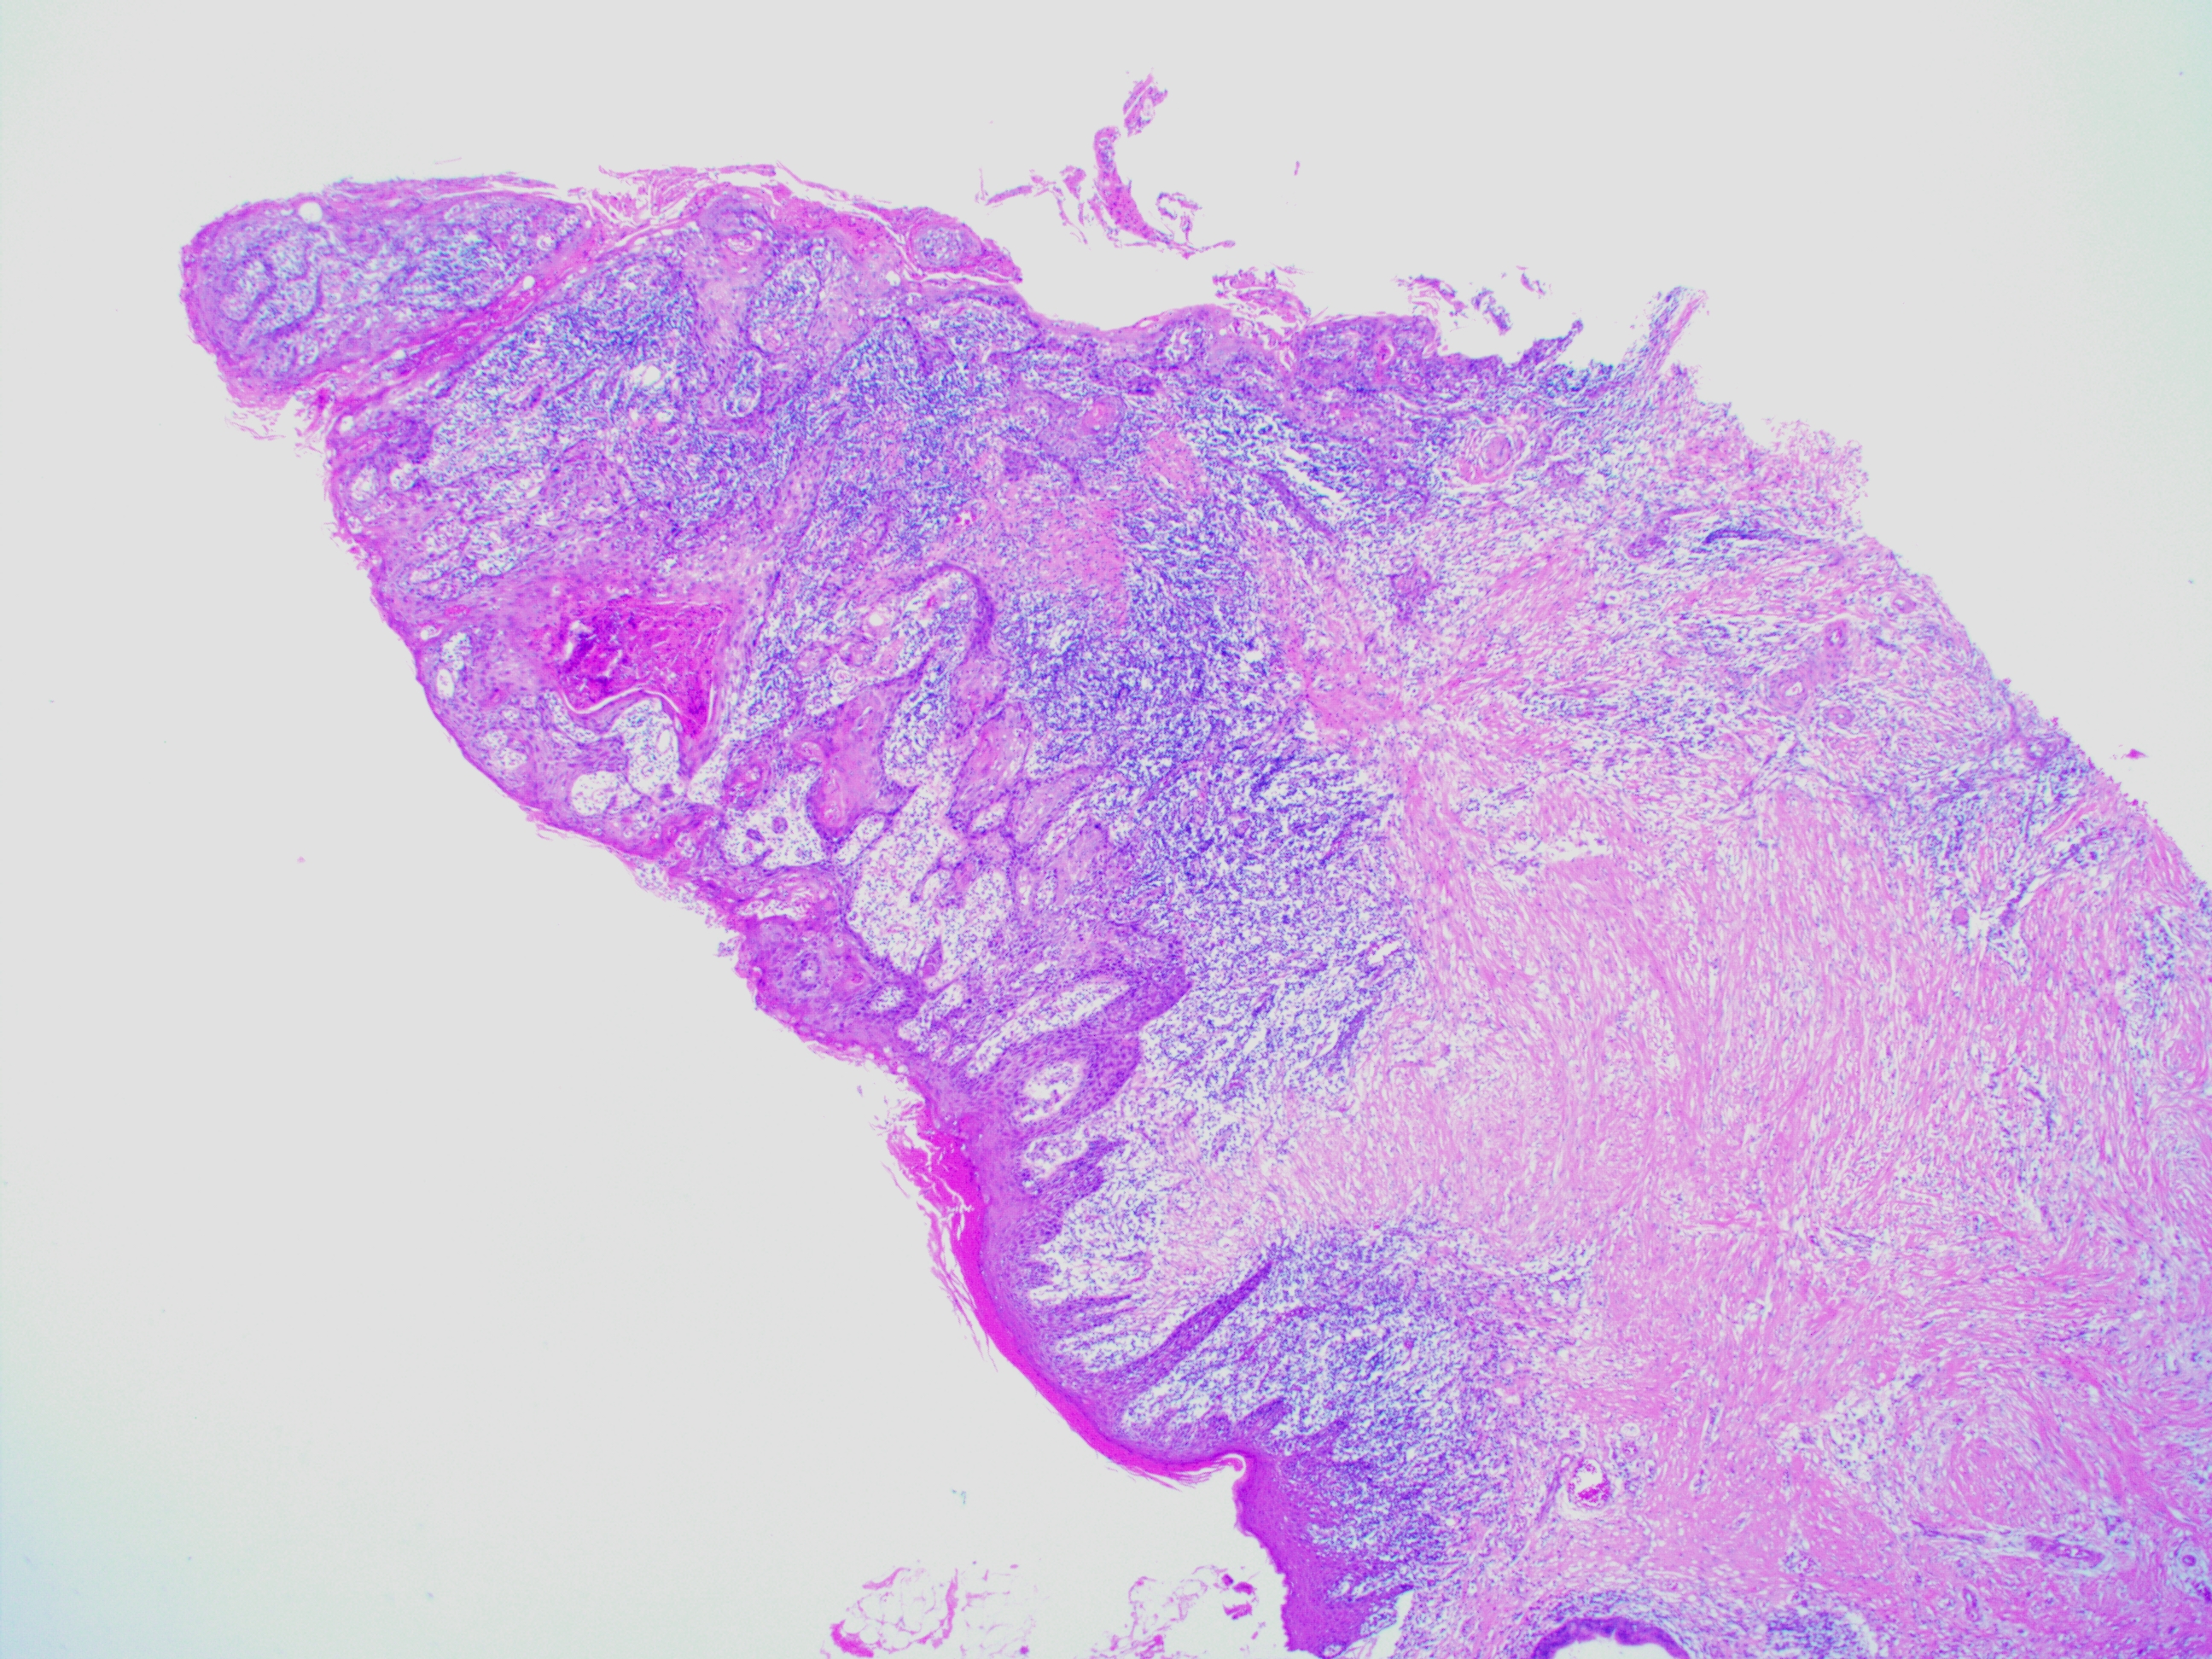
Image 1: H&E stain, total magnification 20×.
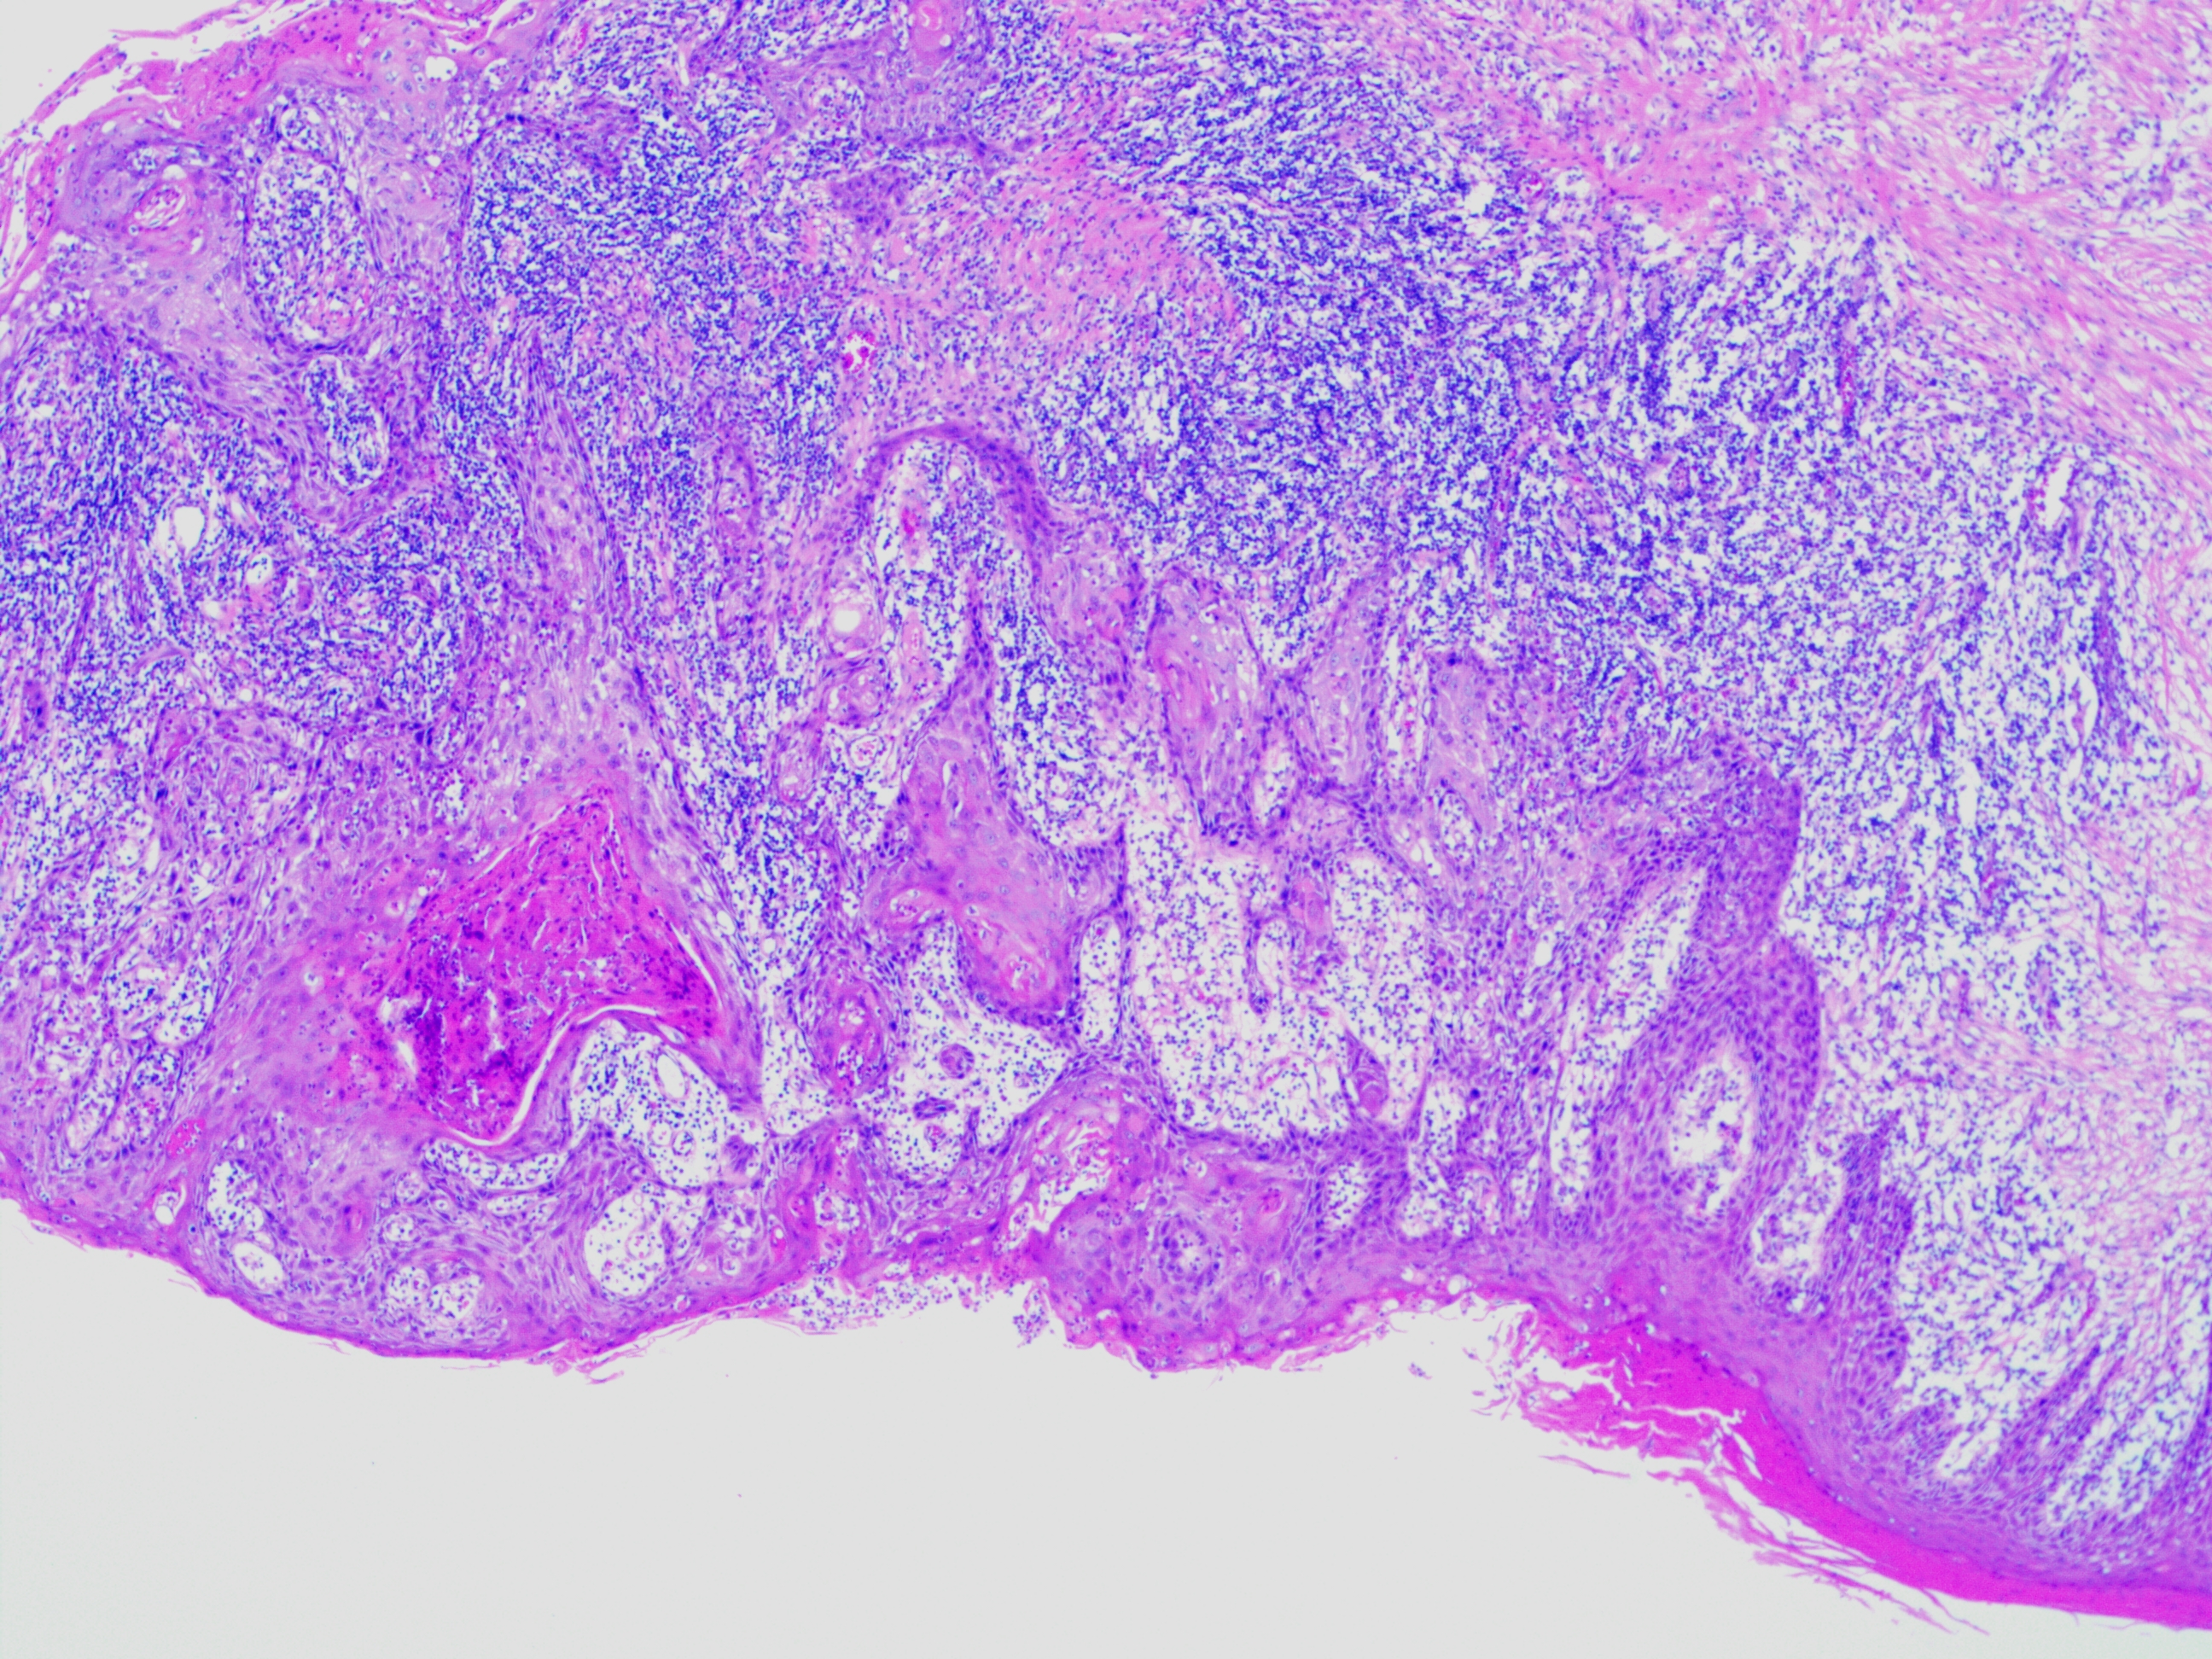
Image 2: H&E stain, total magnification 40×.
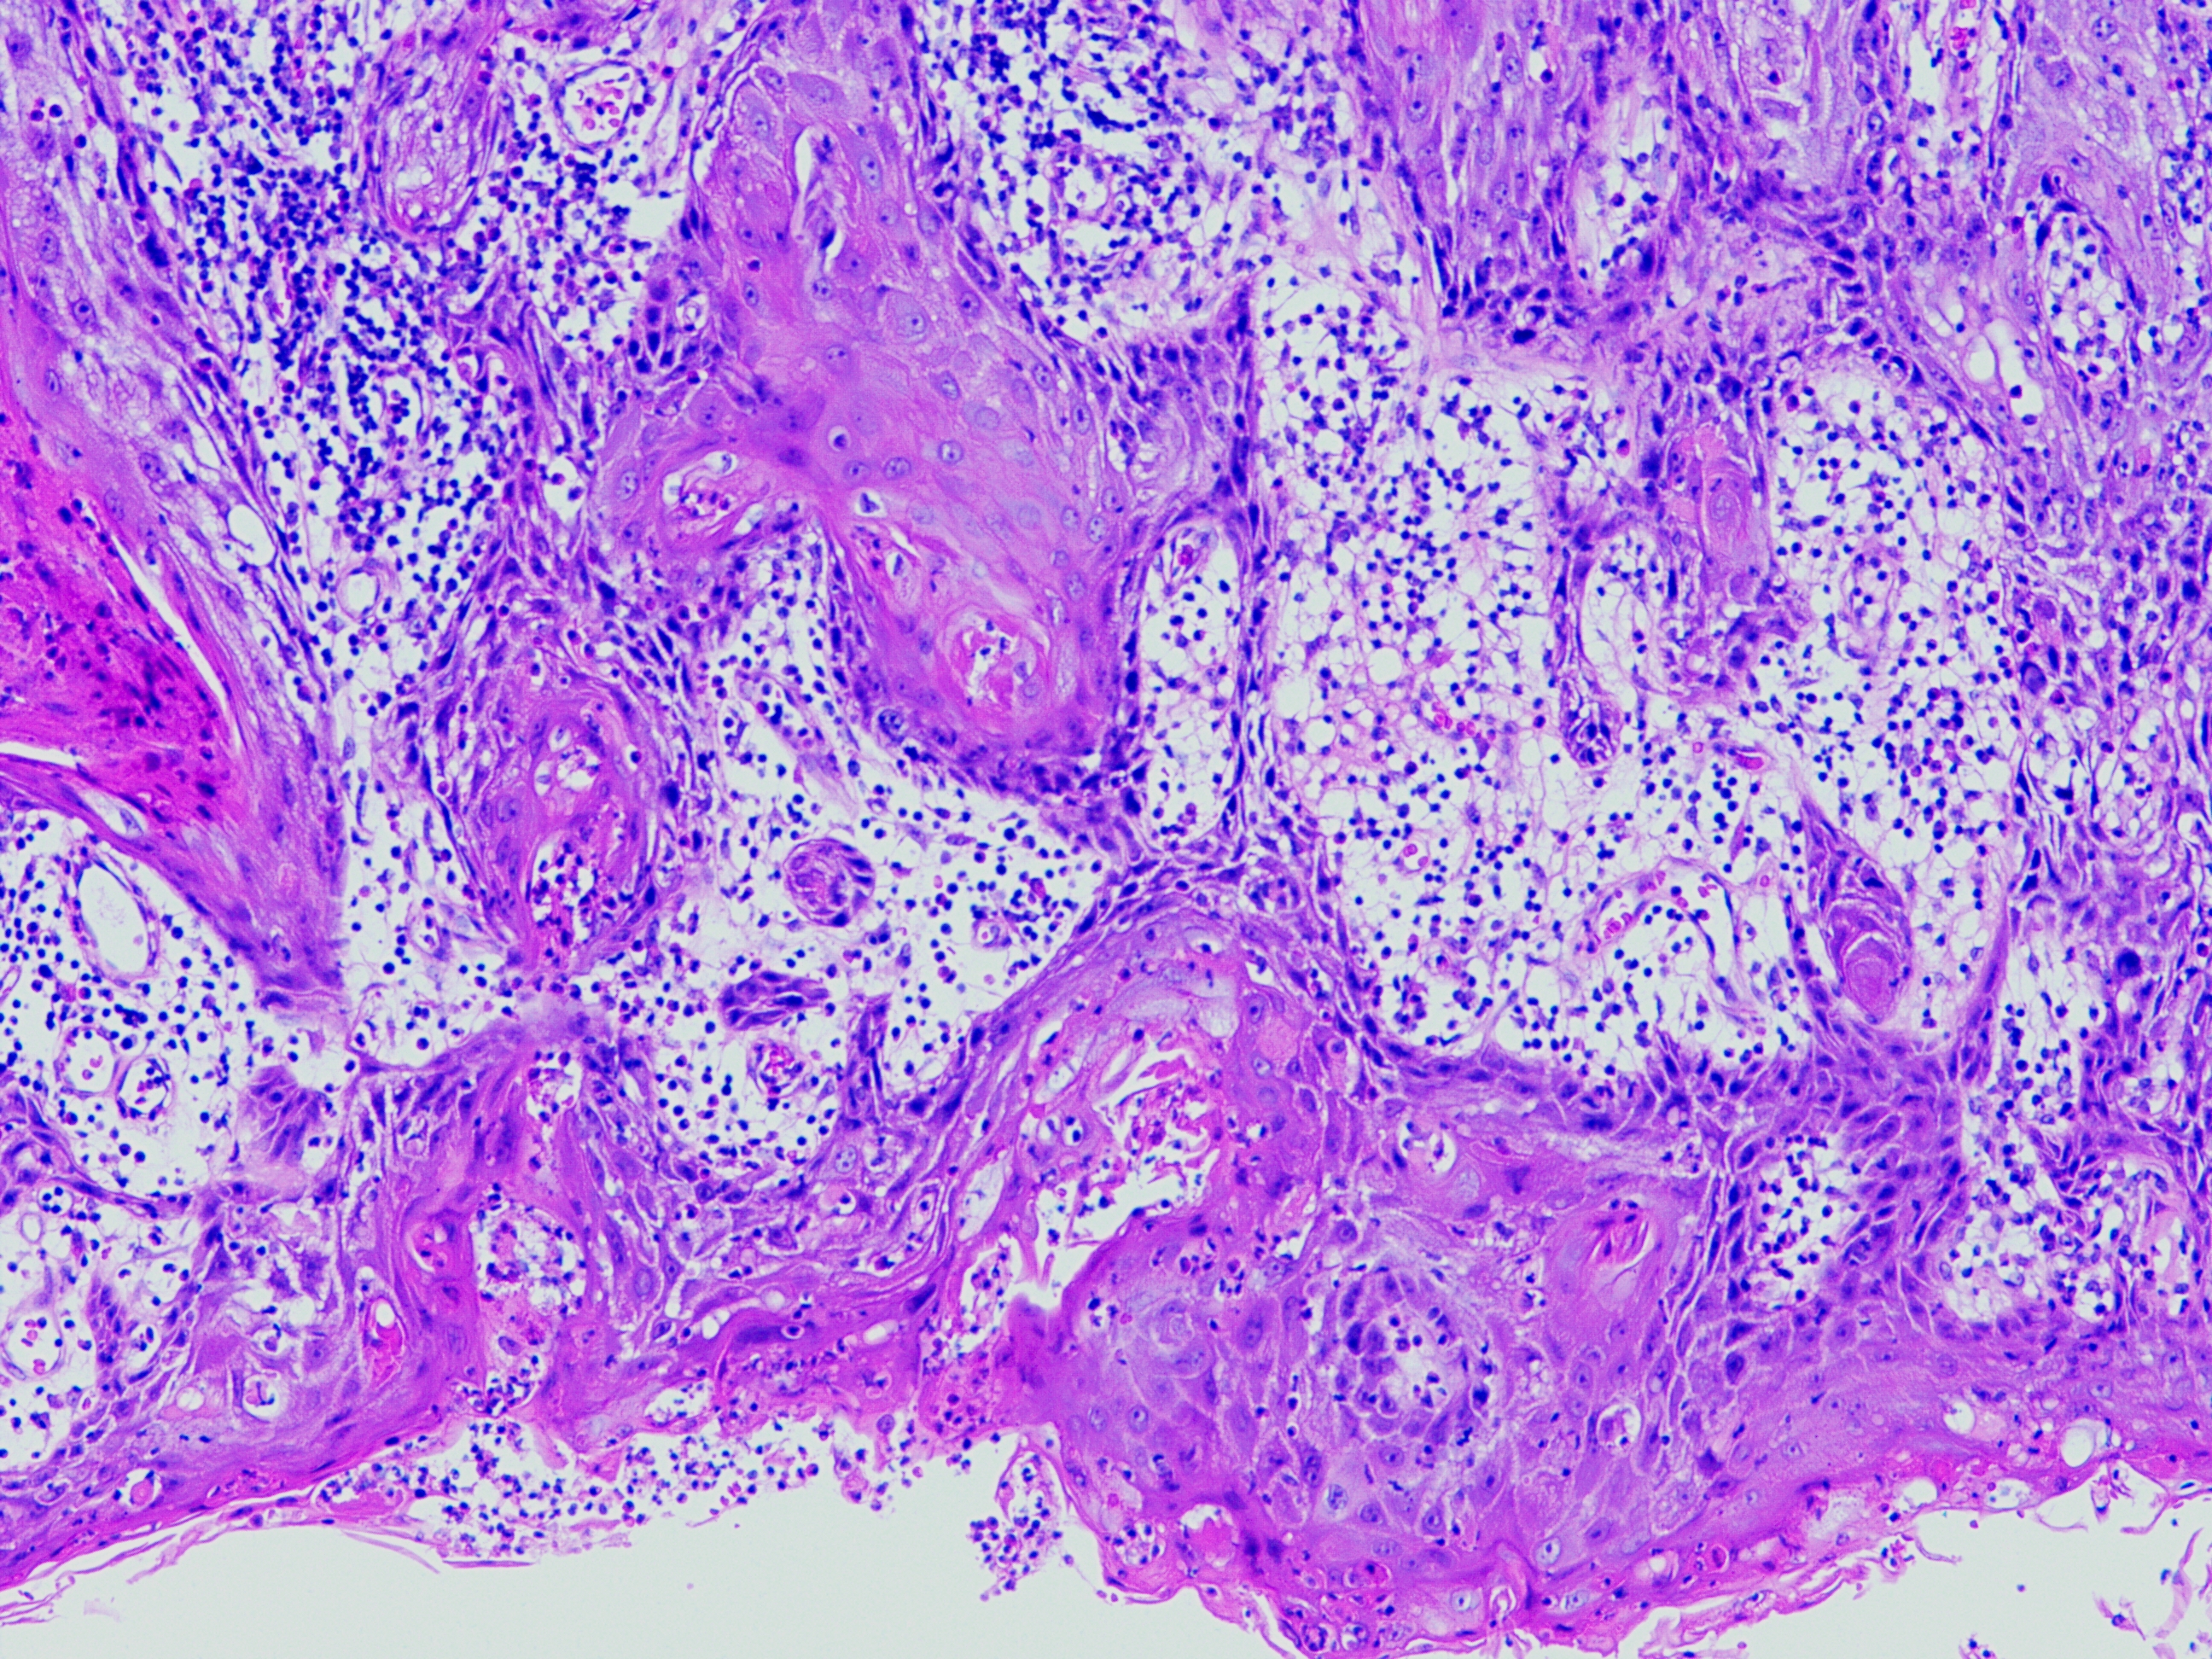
Image 3: H&E stain, total magnification 100×.
Formalin-fixed, paraffin-embedded tissue from the gingiva or jaw, stained with H&E; three microscope photos from the tumor.
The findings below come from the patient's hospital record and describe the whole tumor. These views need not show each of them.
{"diagnosis": "squamous cell carcinoma", "differentiation": "well differentiated", "recorded_in_chart": {"vascular_invasion": false, "perineural_invasion": false, "lymph_node_metastasis": false, "surgical_margin": "clear of tumor"}}